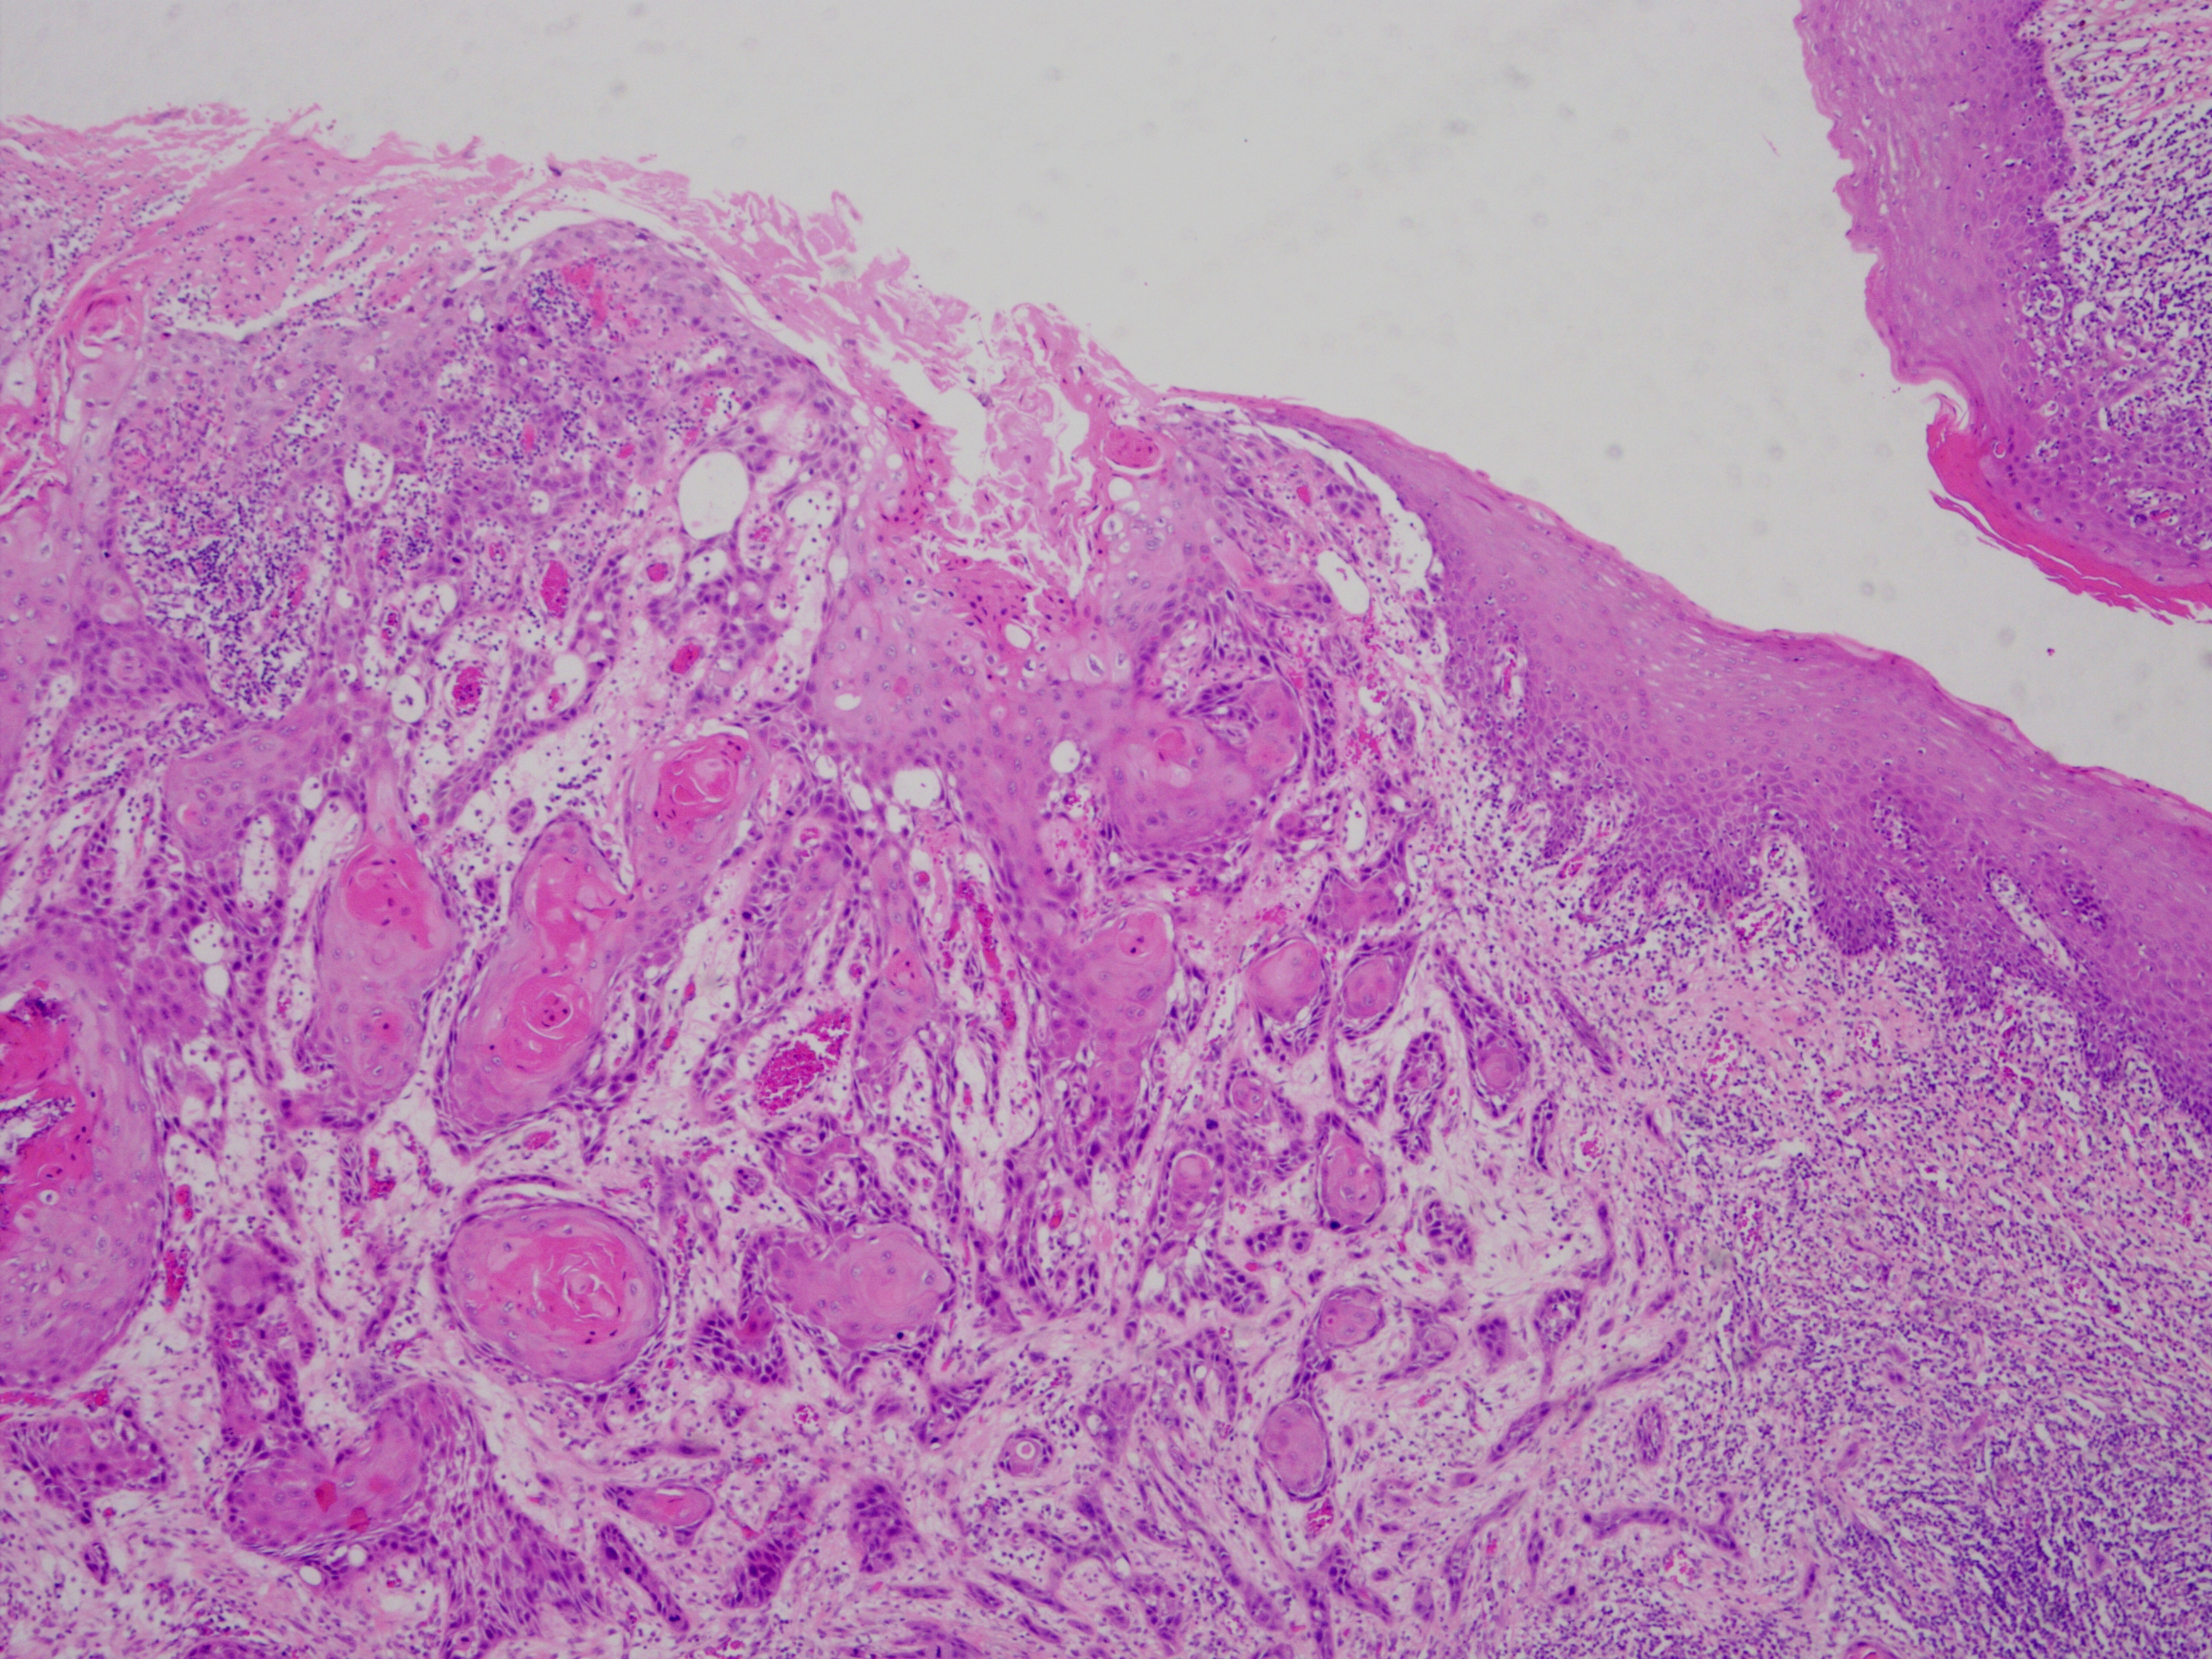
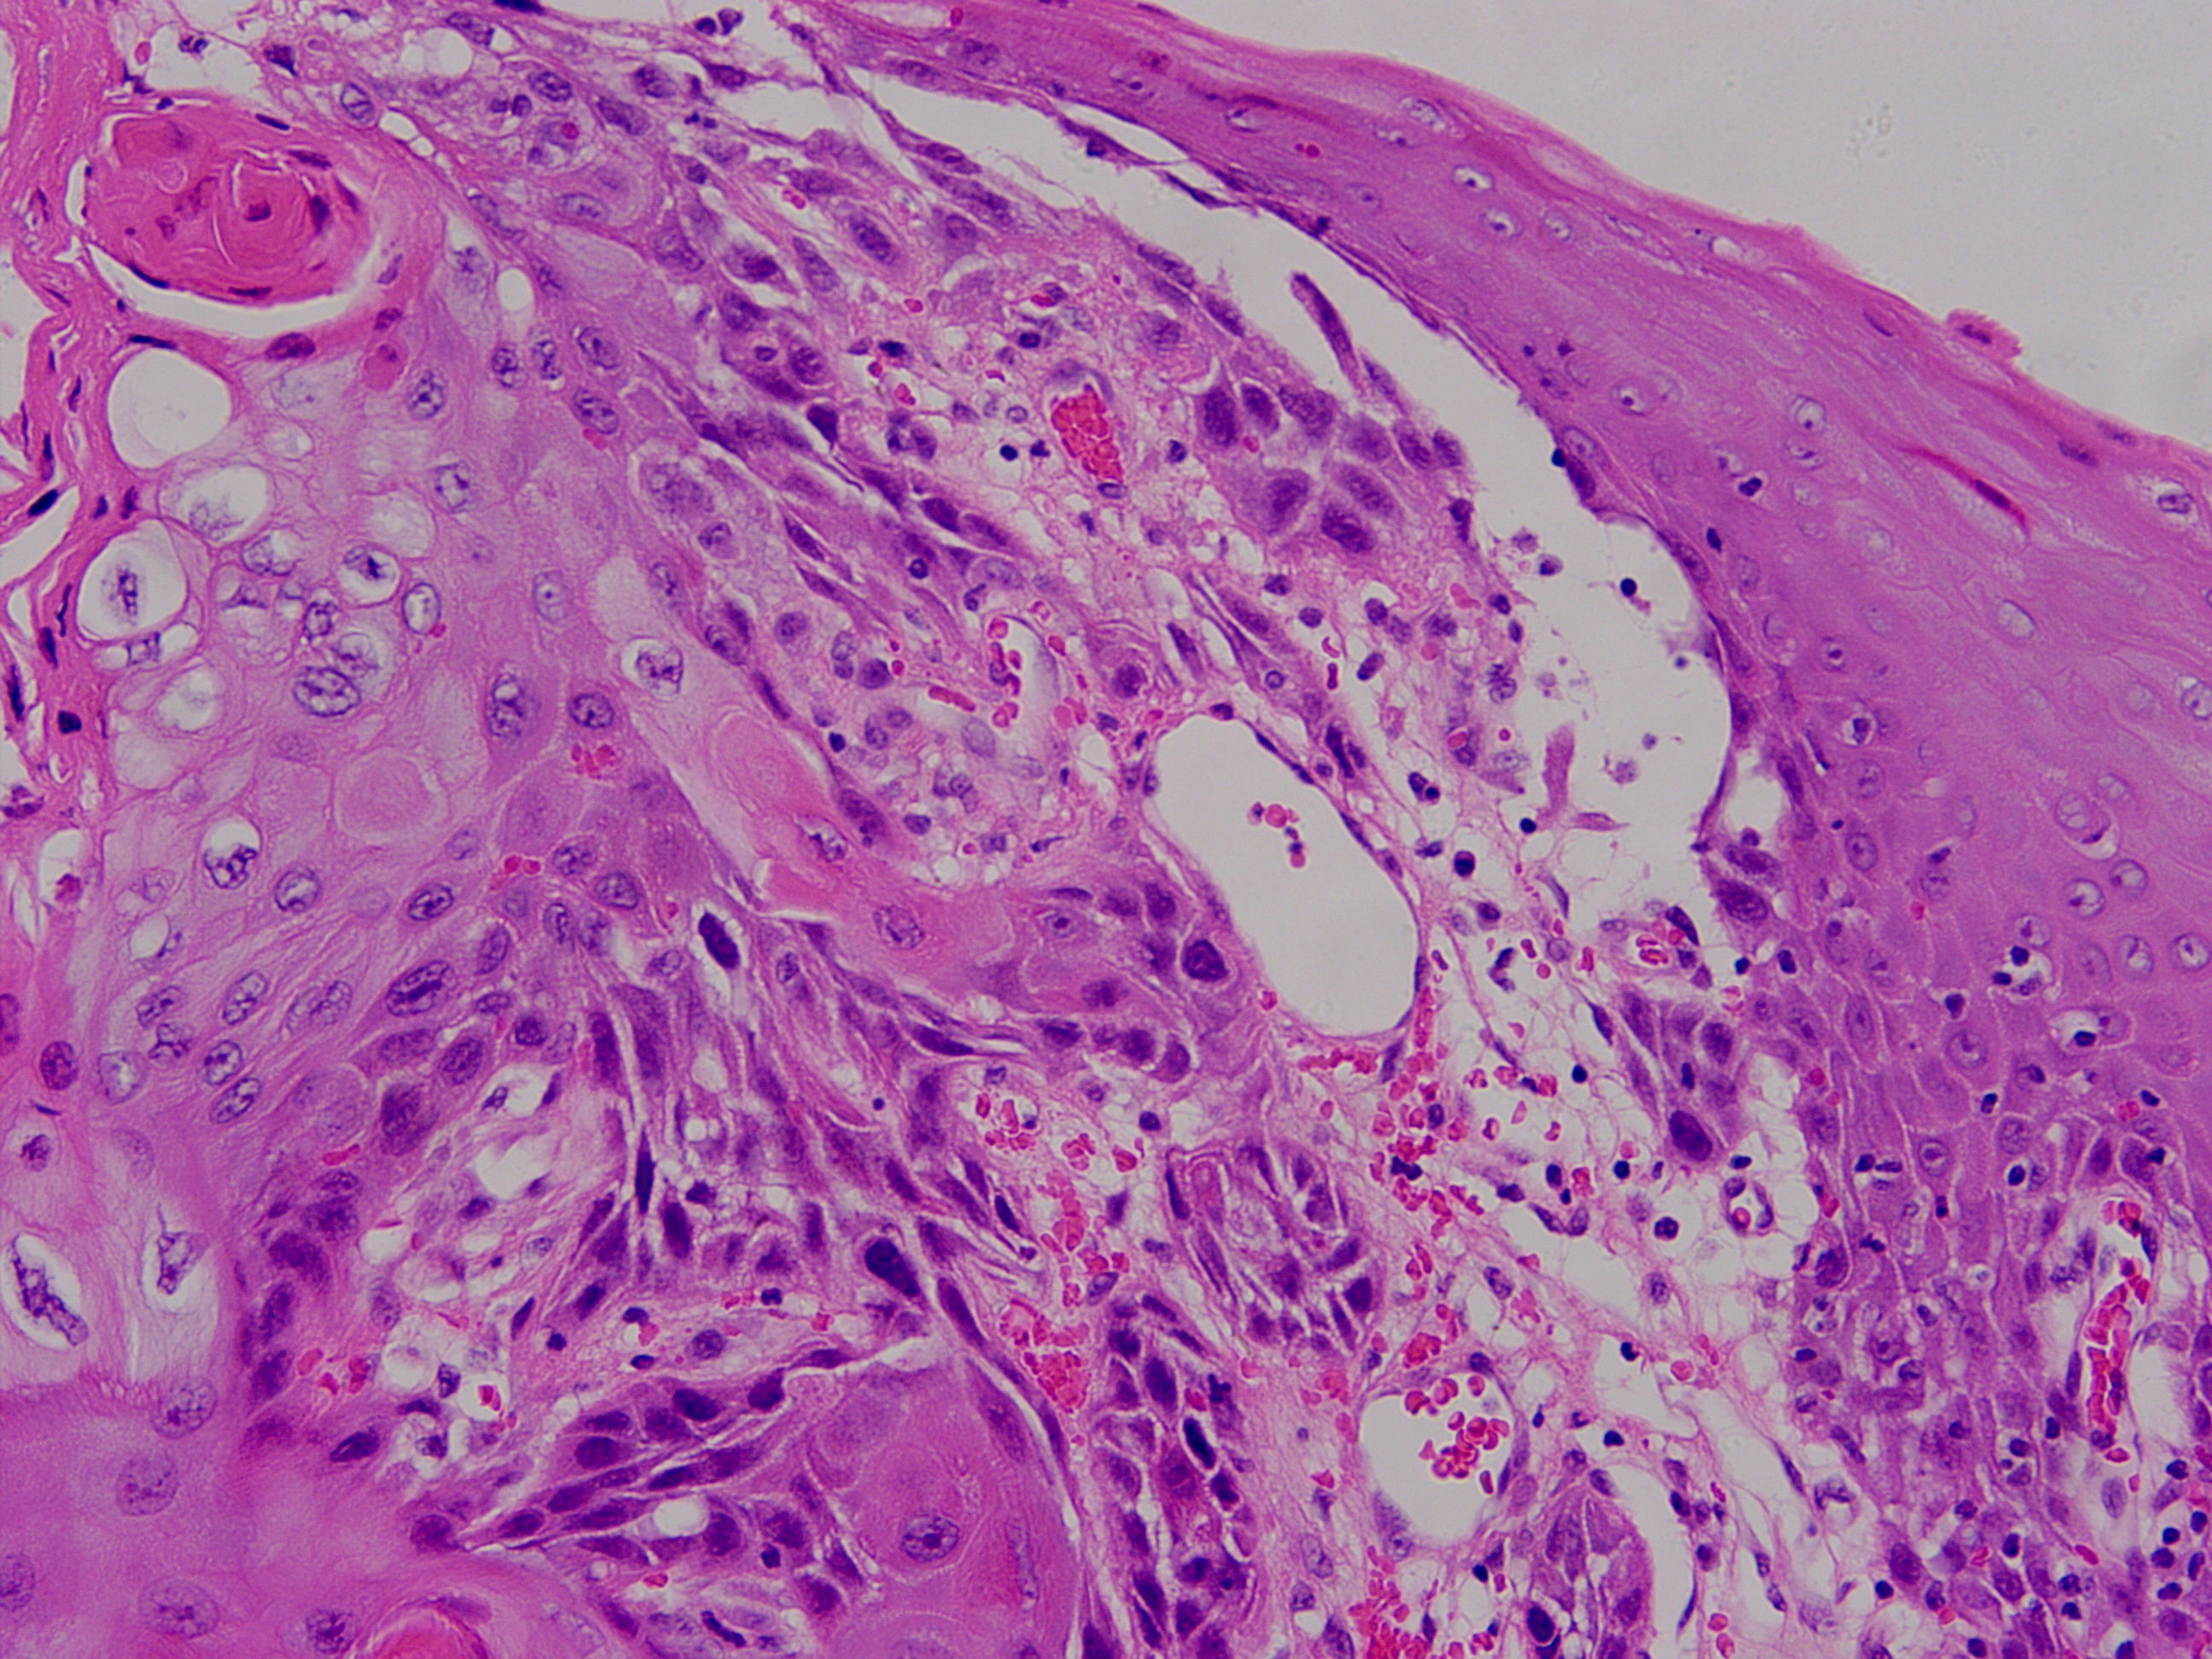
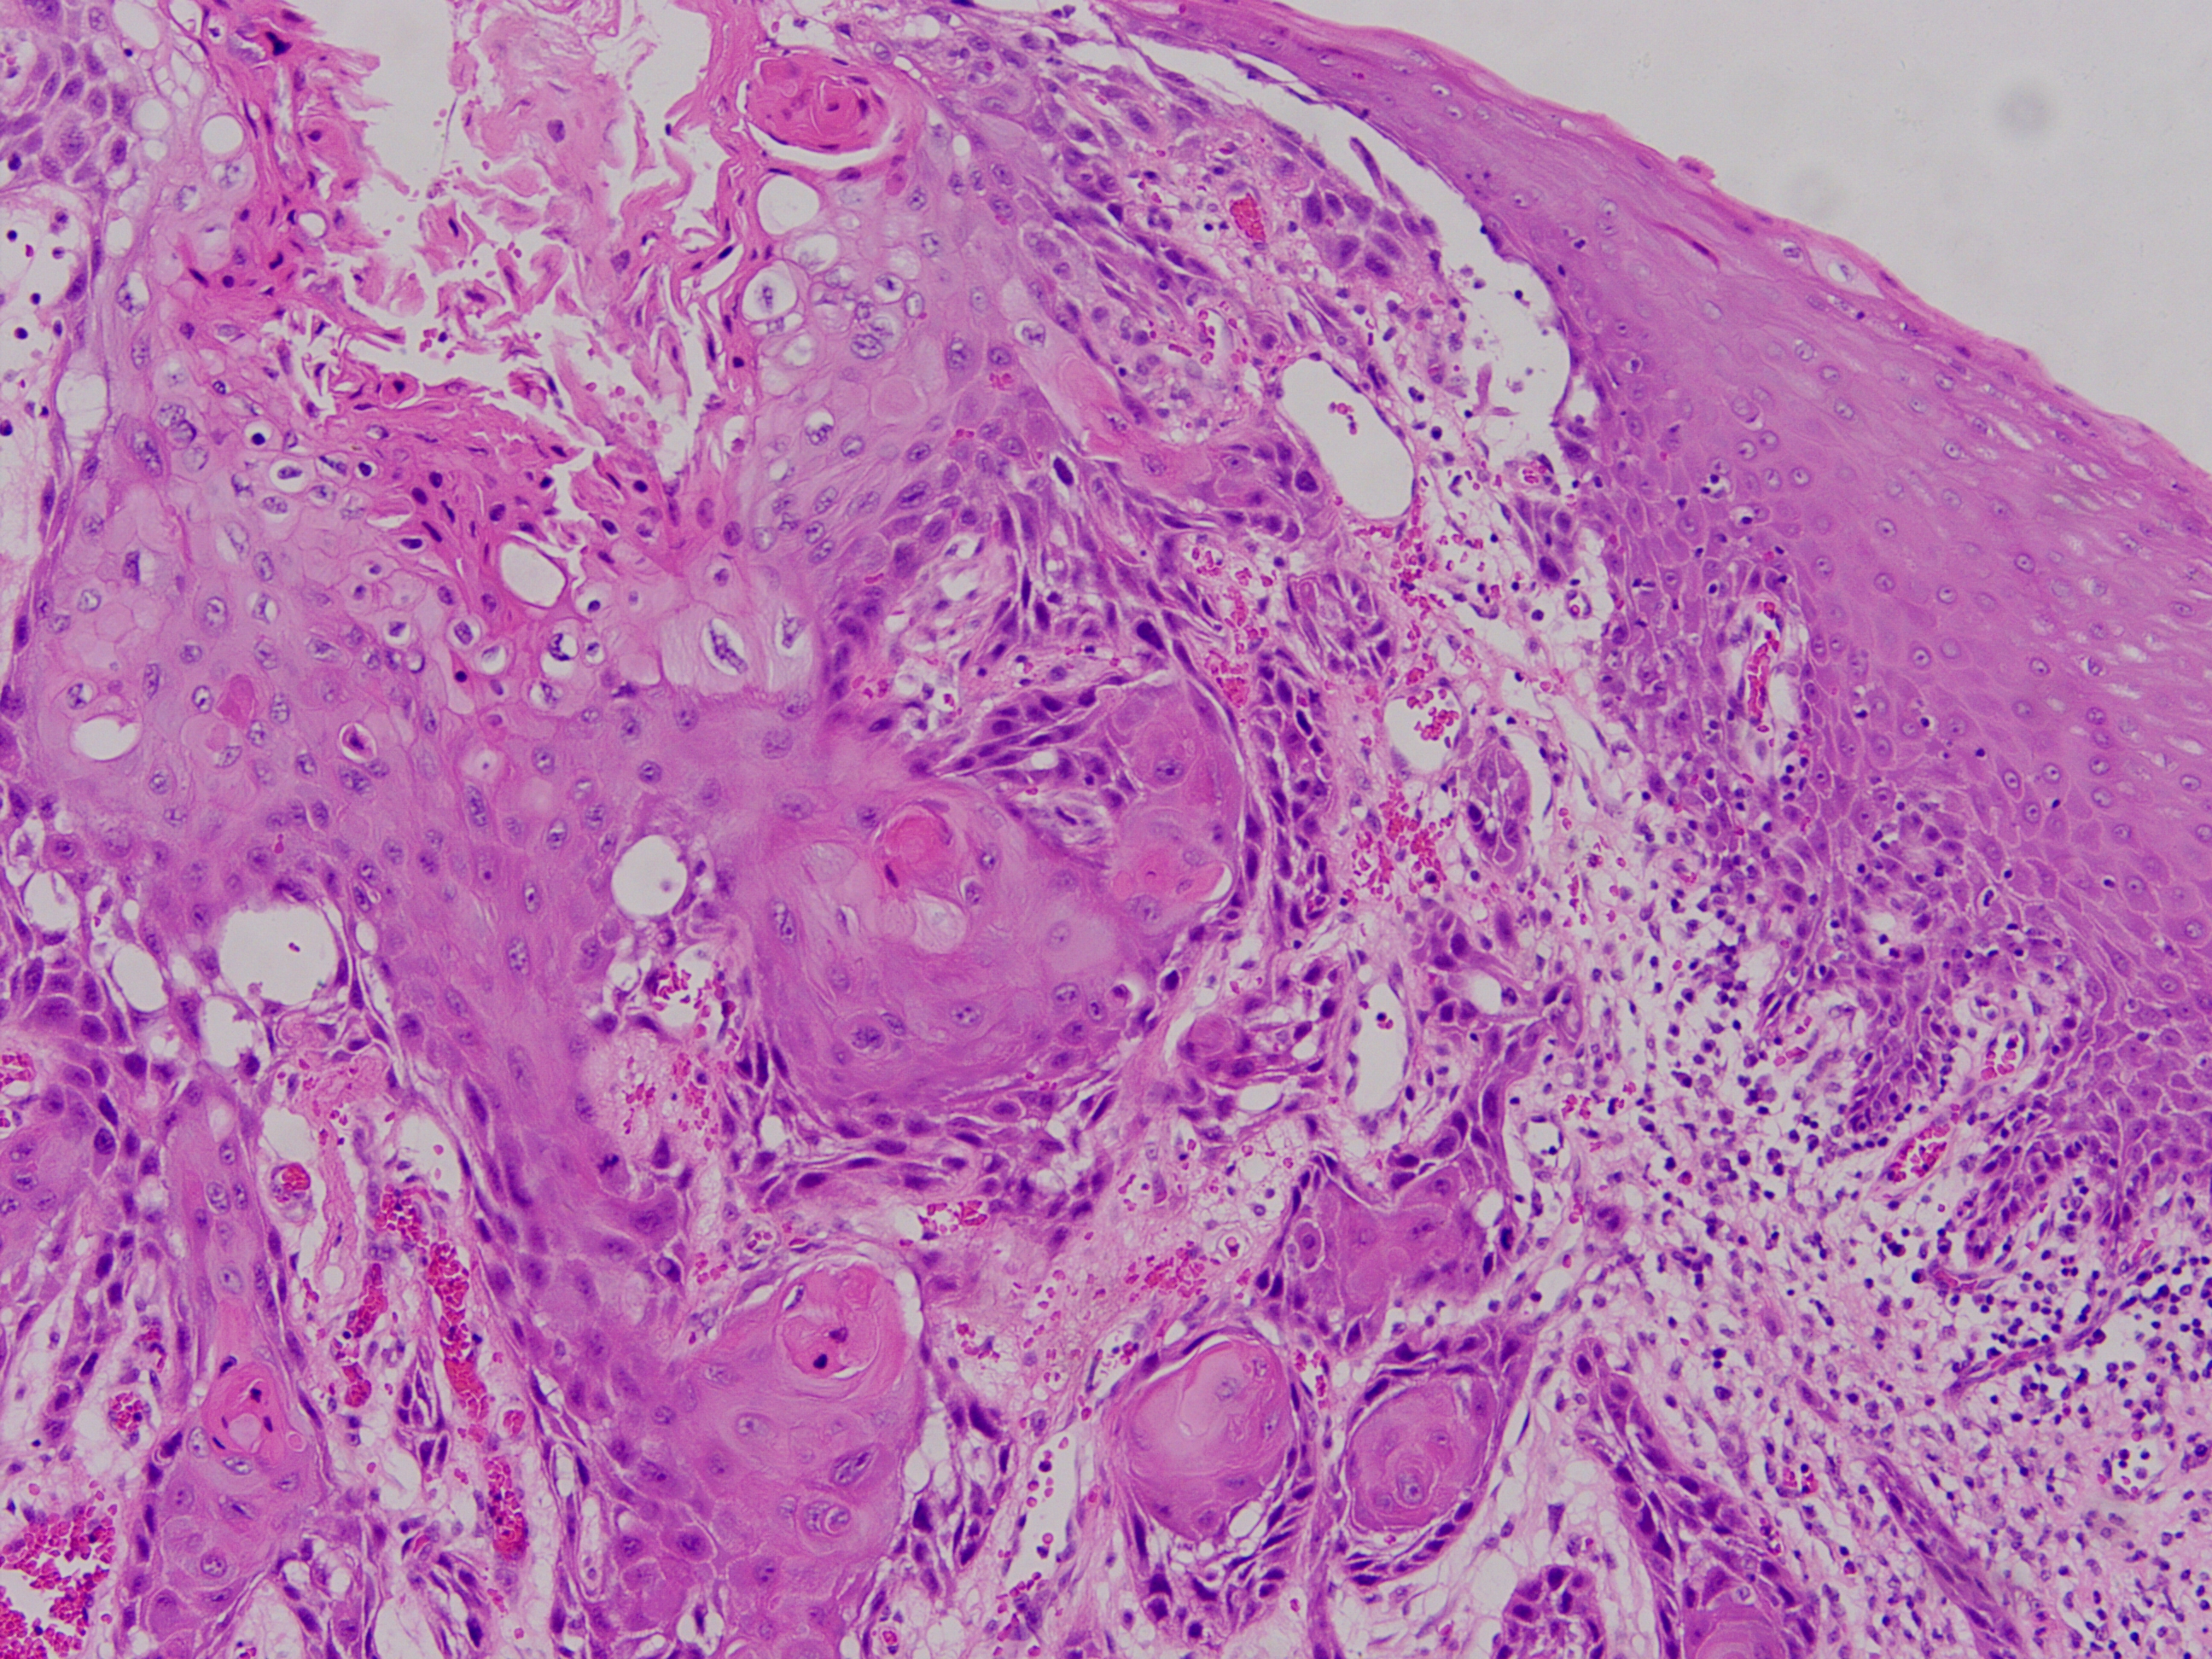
Three views of one area using 4x, 20x and 10x objectives, in that order: a lesion removed from the tongue, stained with H&E, showing the lesion.
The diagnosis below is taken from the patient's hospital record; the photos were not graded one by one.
{
  "diagnosis": "squamous cell carcinoma",
  "differentiation": "moderately differentiated"
}